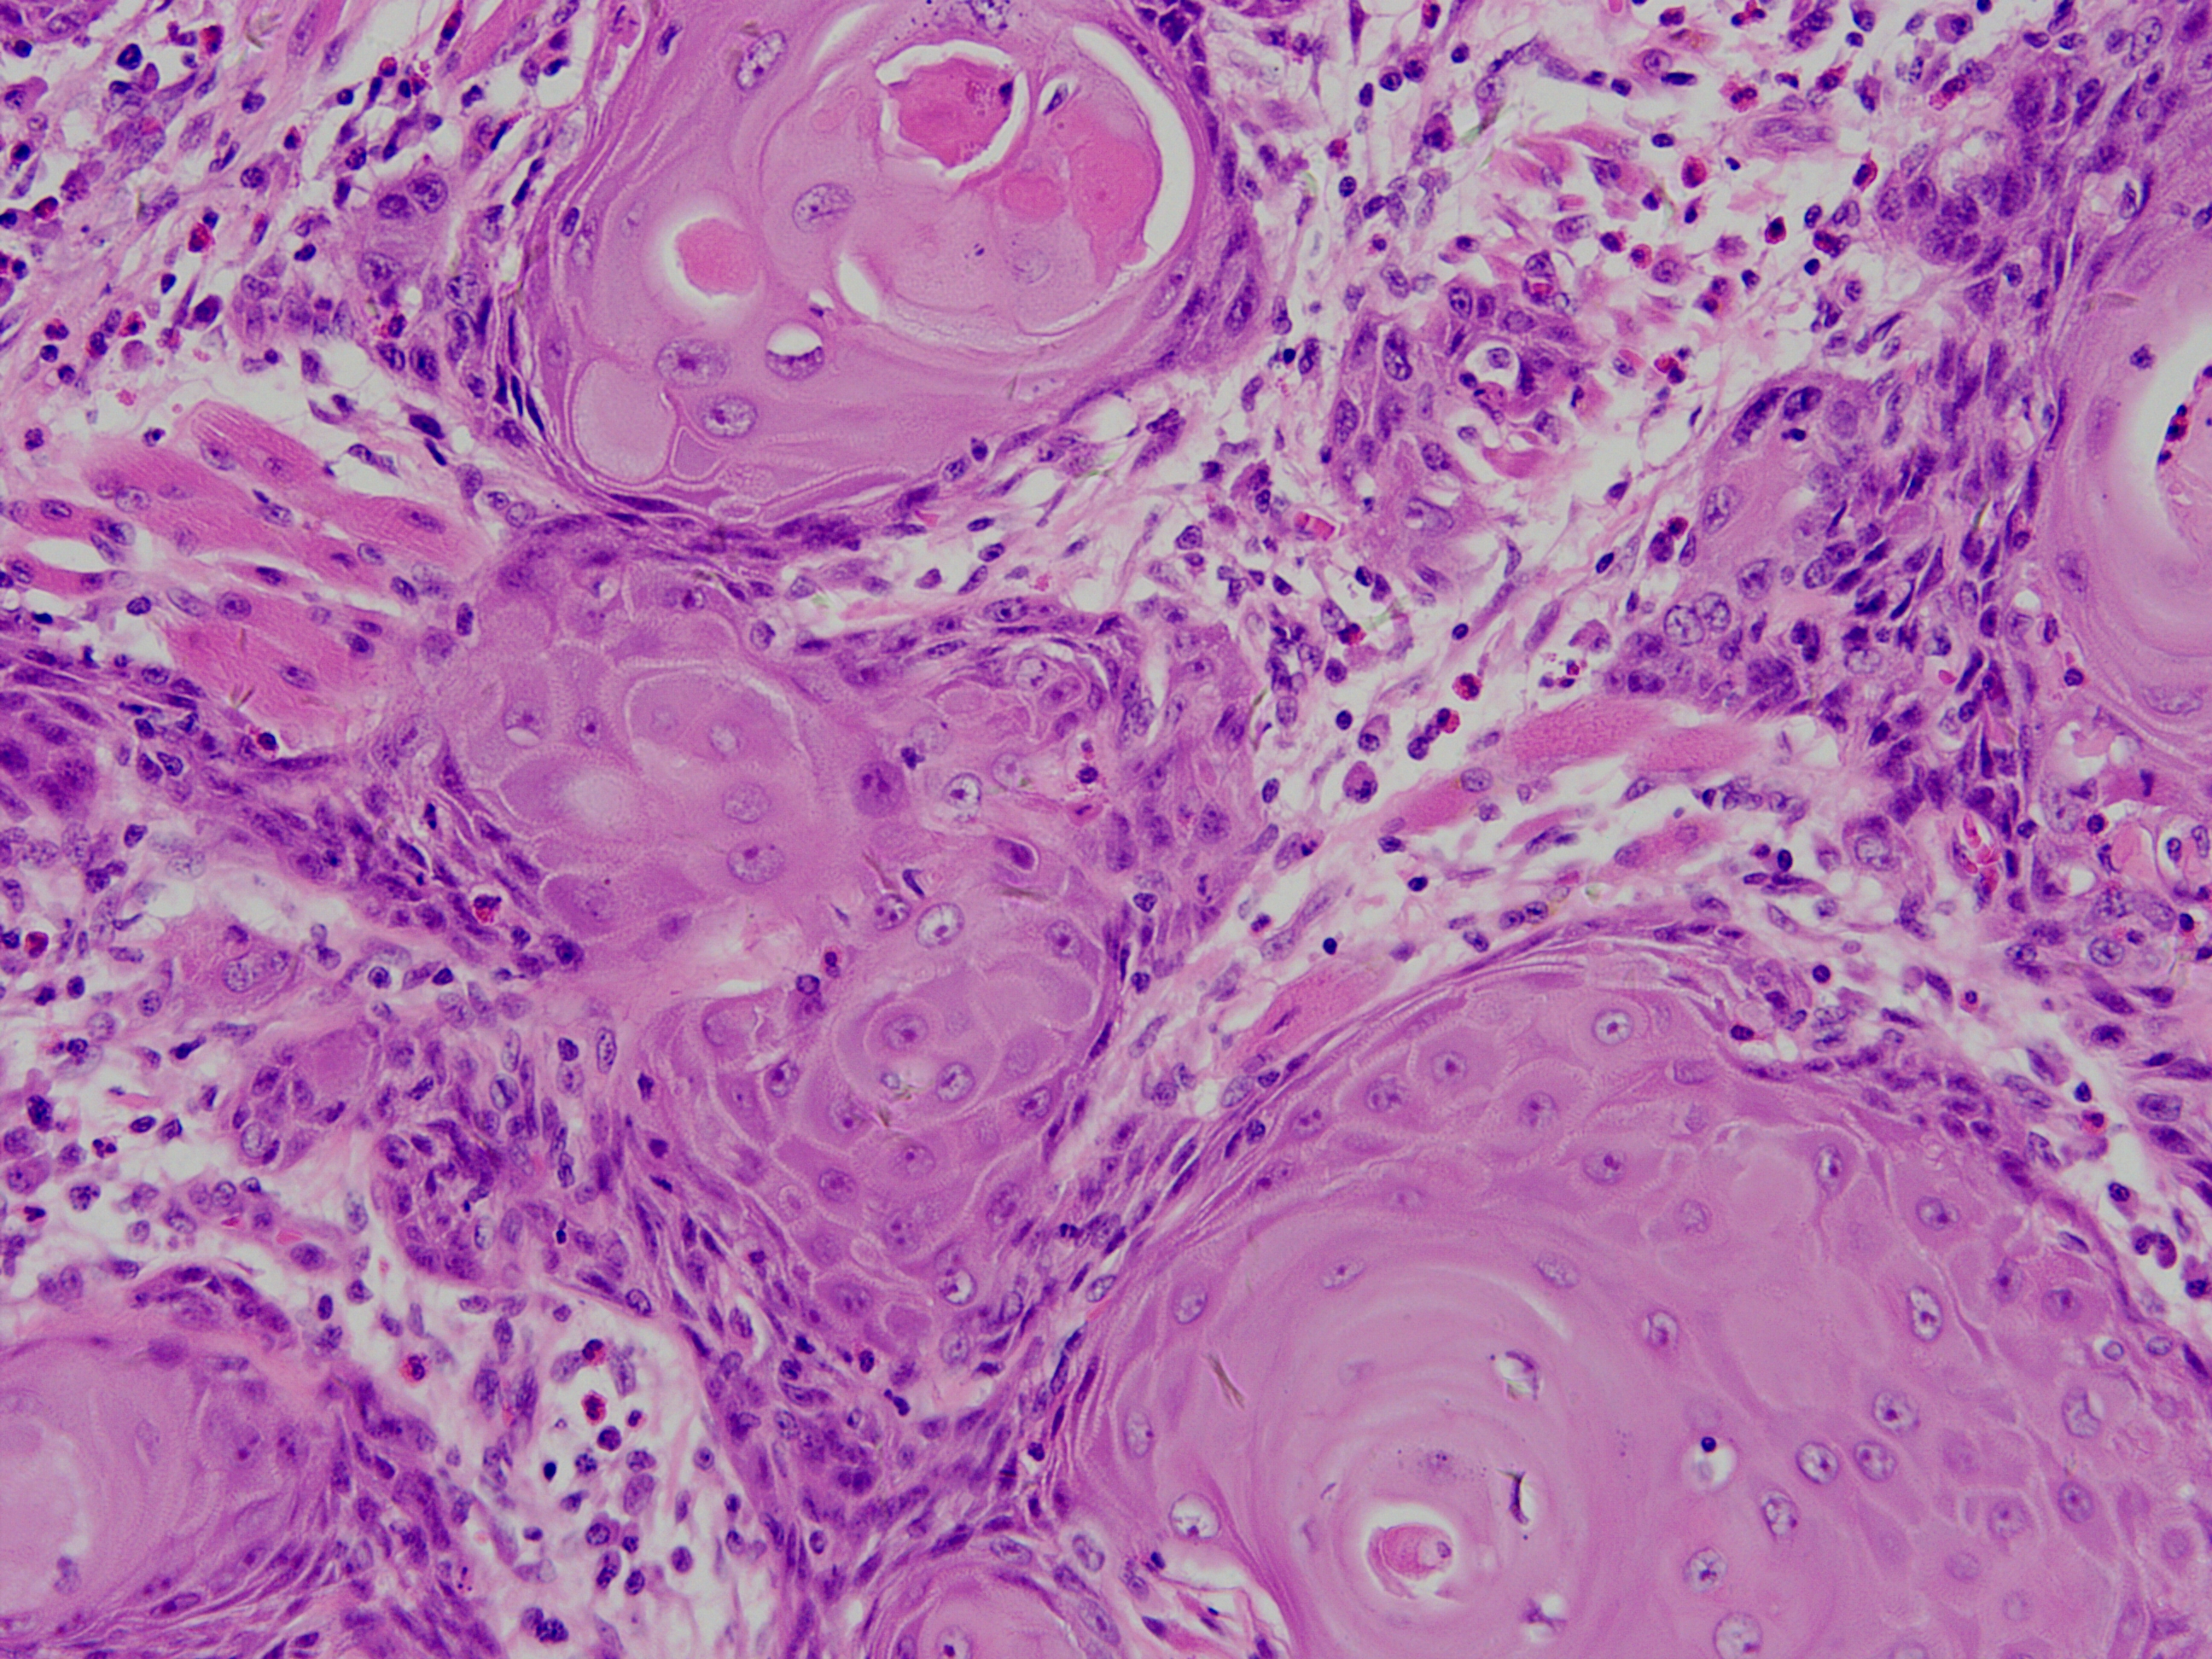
View 1: total magnification 200×.
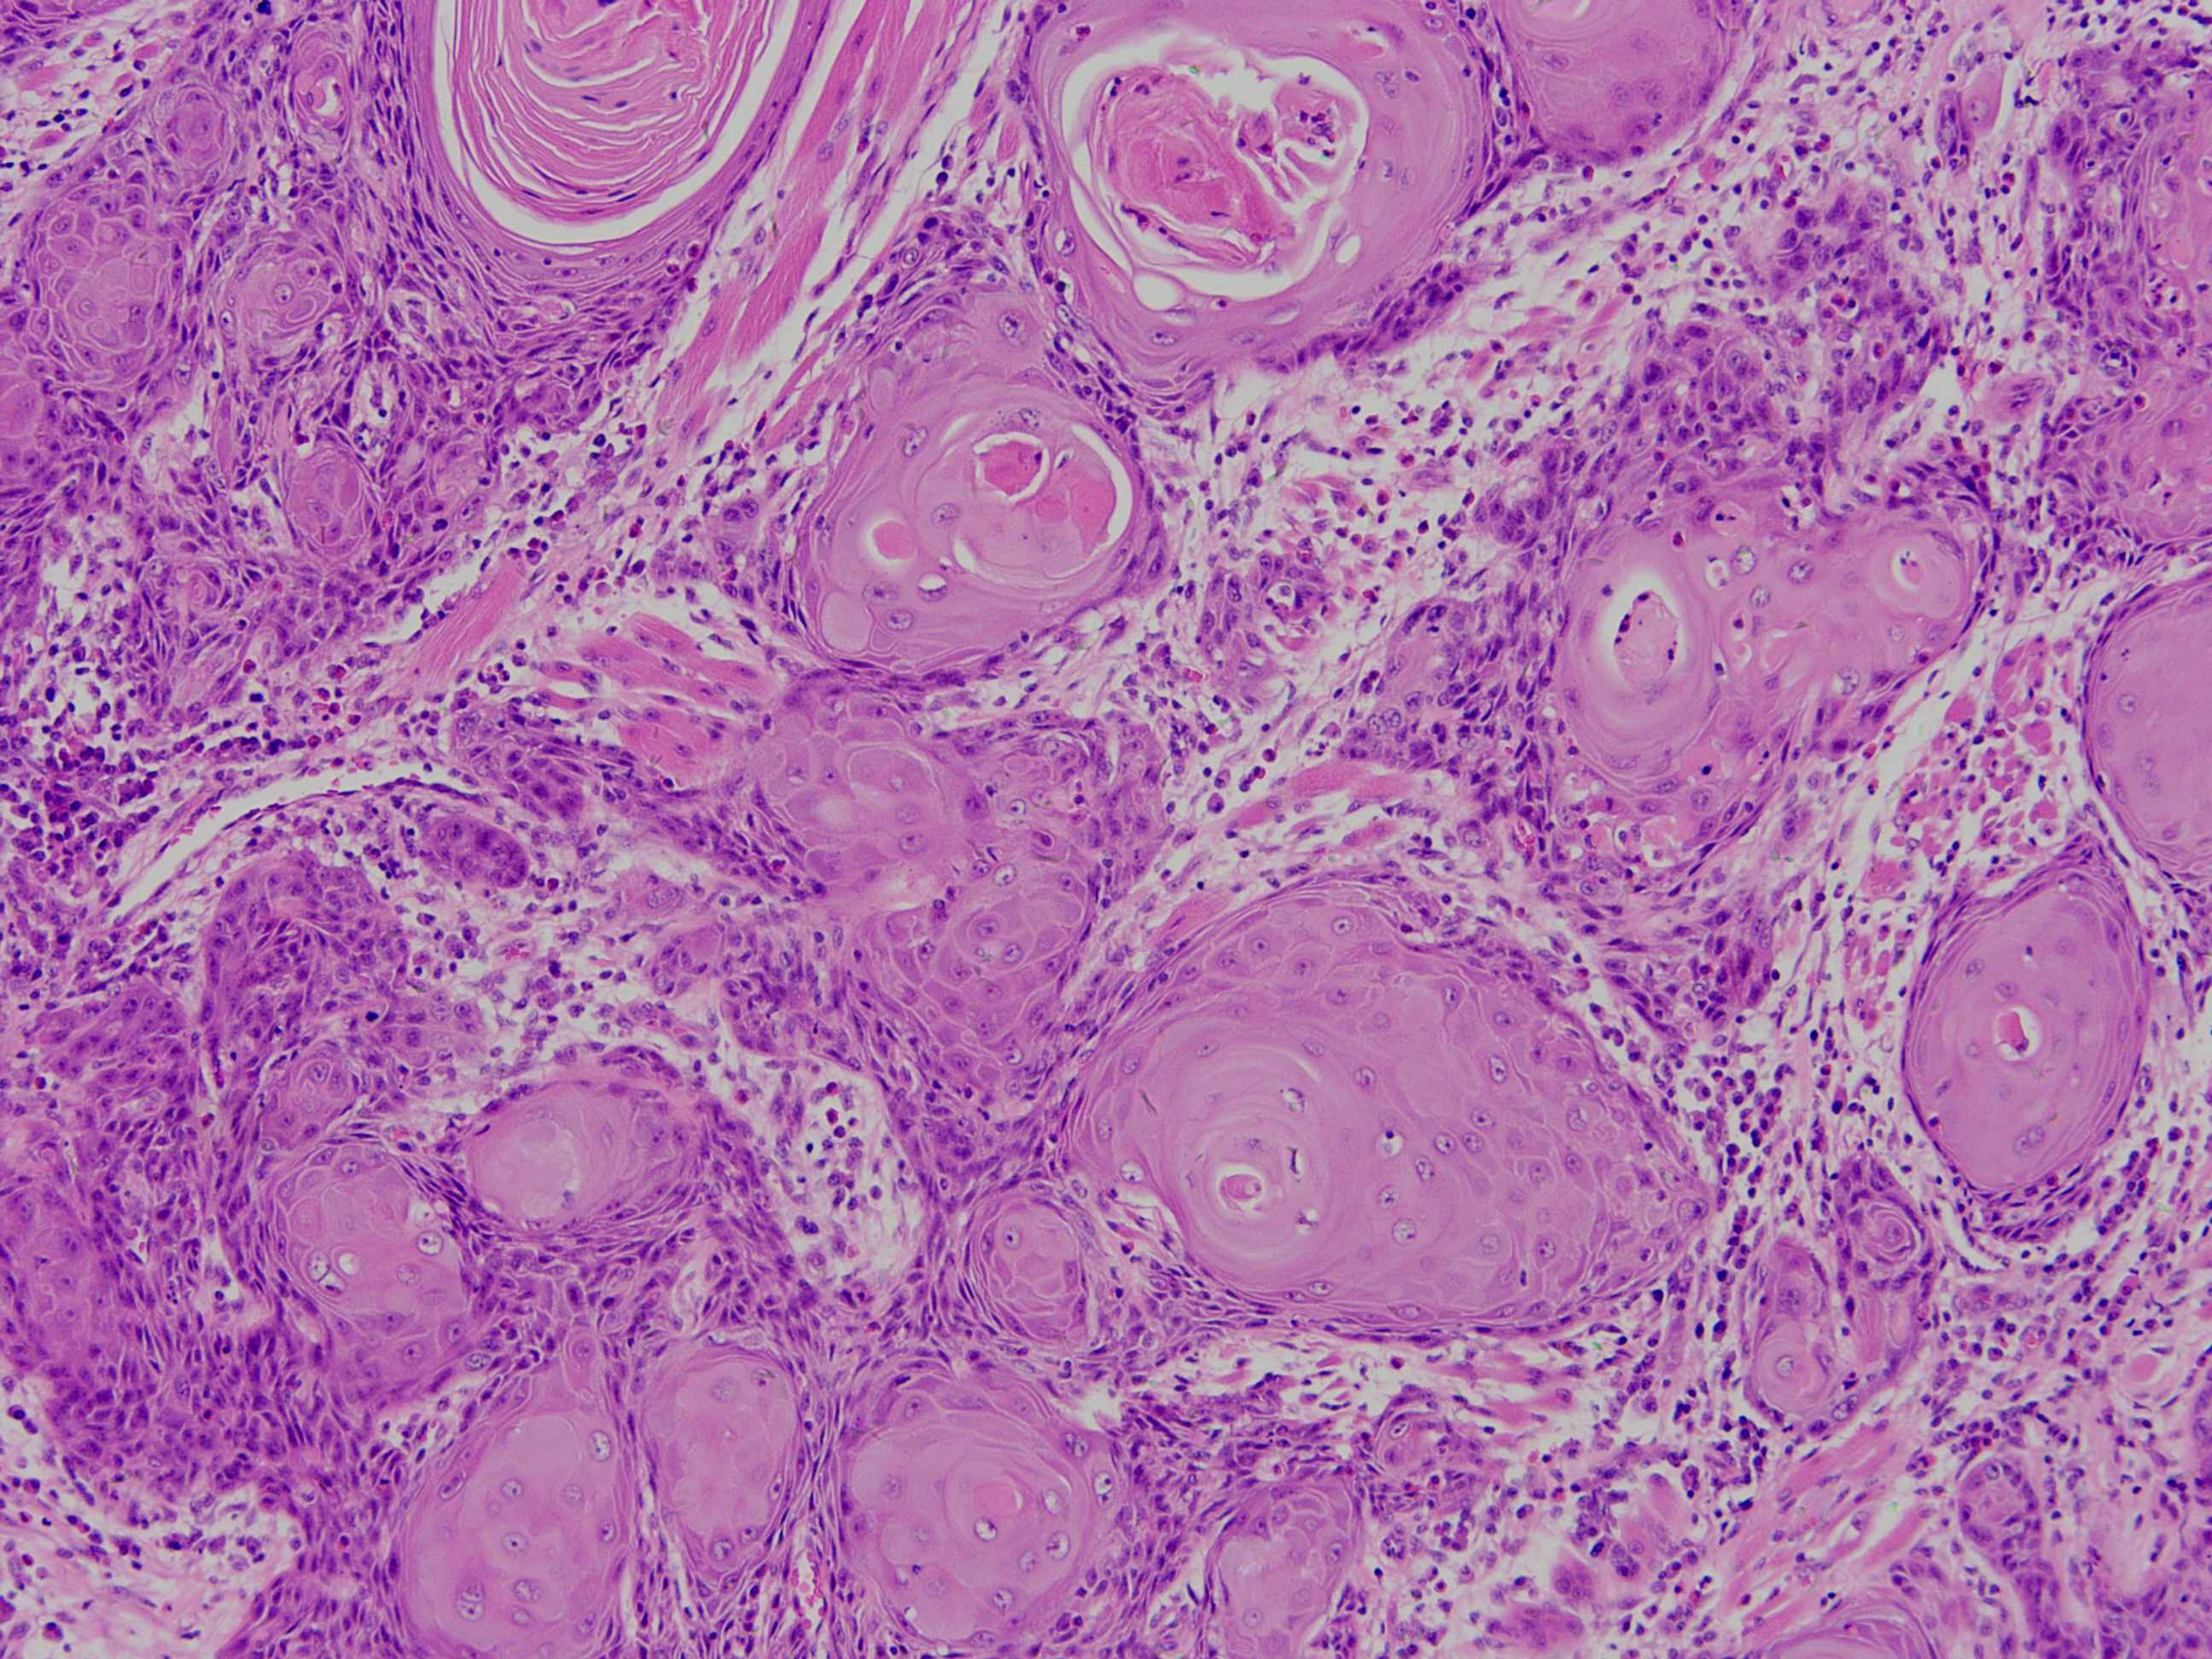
View 2: total magnification 100×.
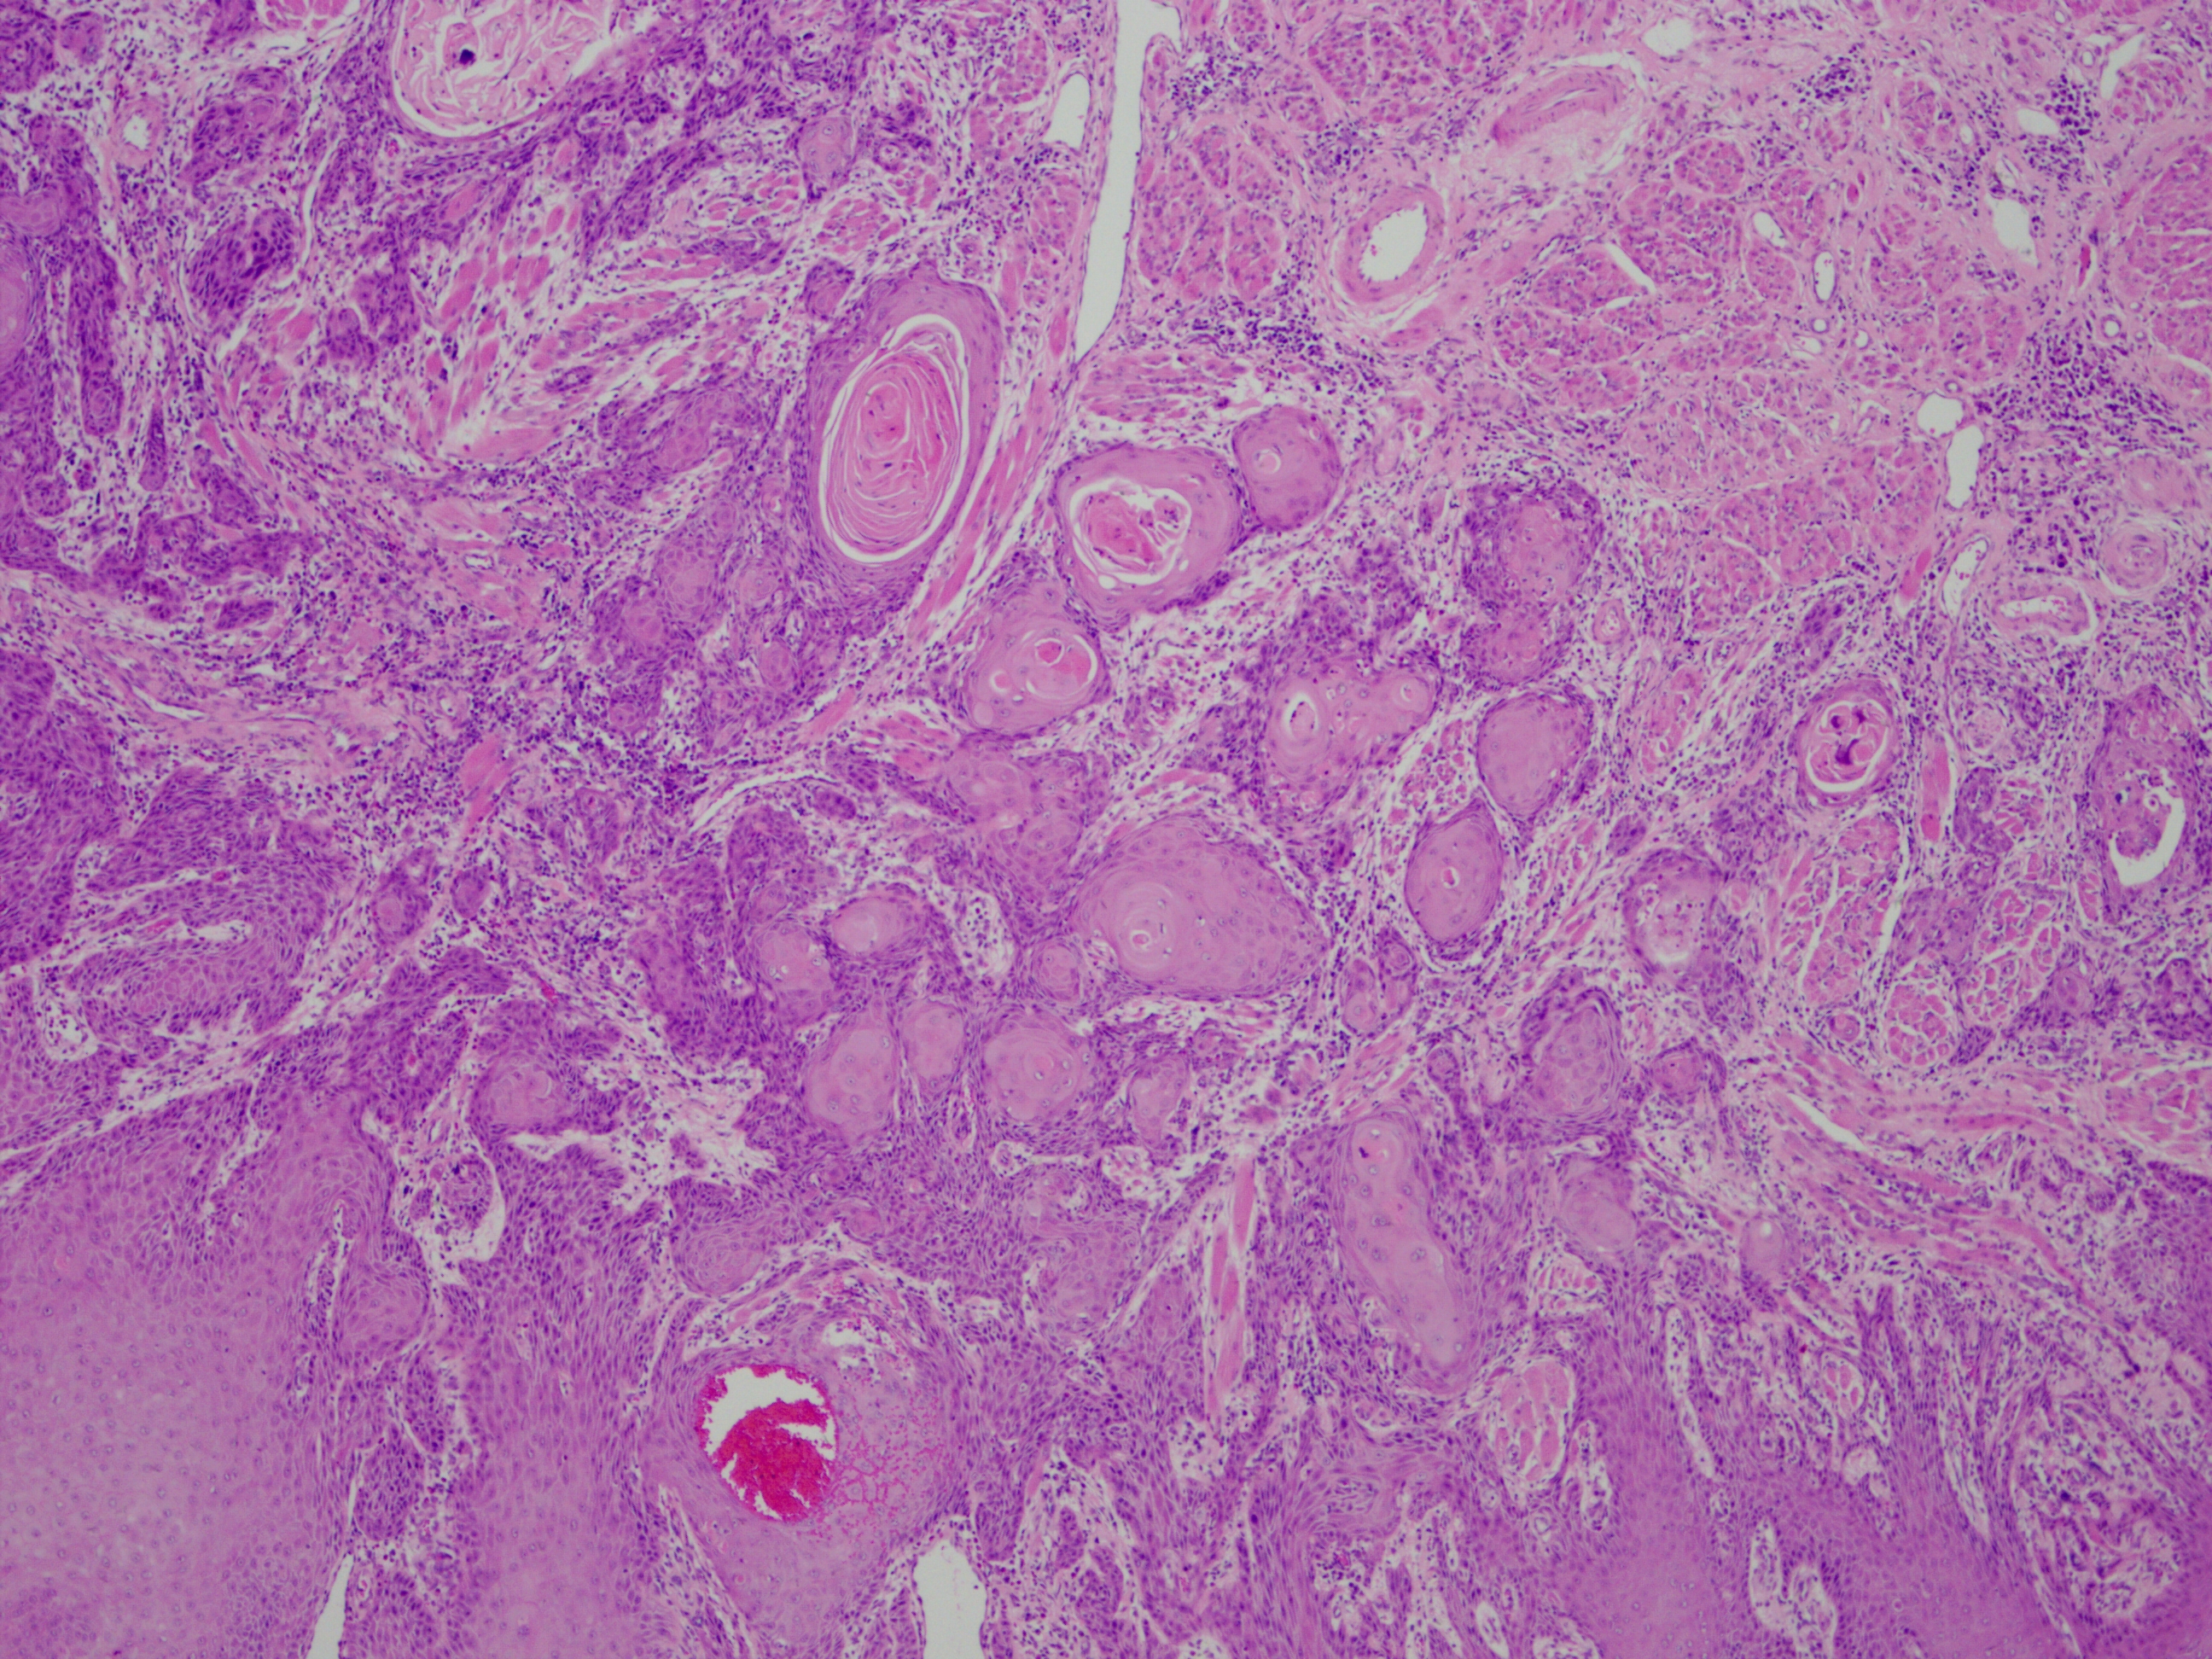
View 3: total magnification 40×.
Hematoxylin and eosin section from the tongue, with the core of the tumor photographed through the microscope.
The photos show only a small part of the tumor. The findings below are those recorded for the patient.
The tumor was diagnosed as moderately differentiated squamous cell carcinoma of the tongue. The record shows no perineural invasion (PNI), vascular invasion or metastasis to head and neck lymph nodes. The record gives the resection margin as clear of tumor.